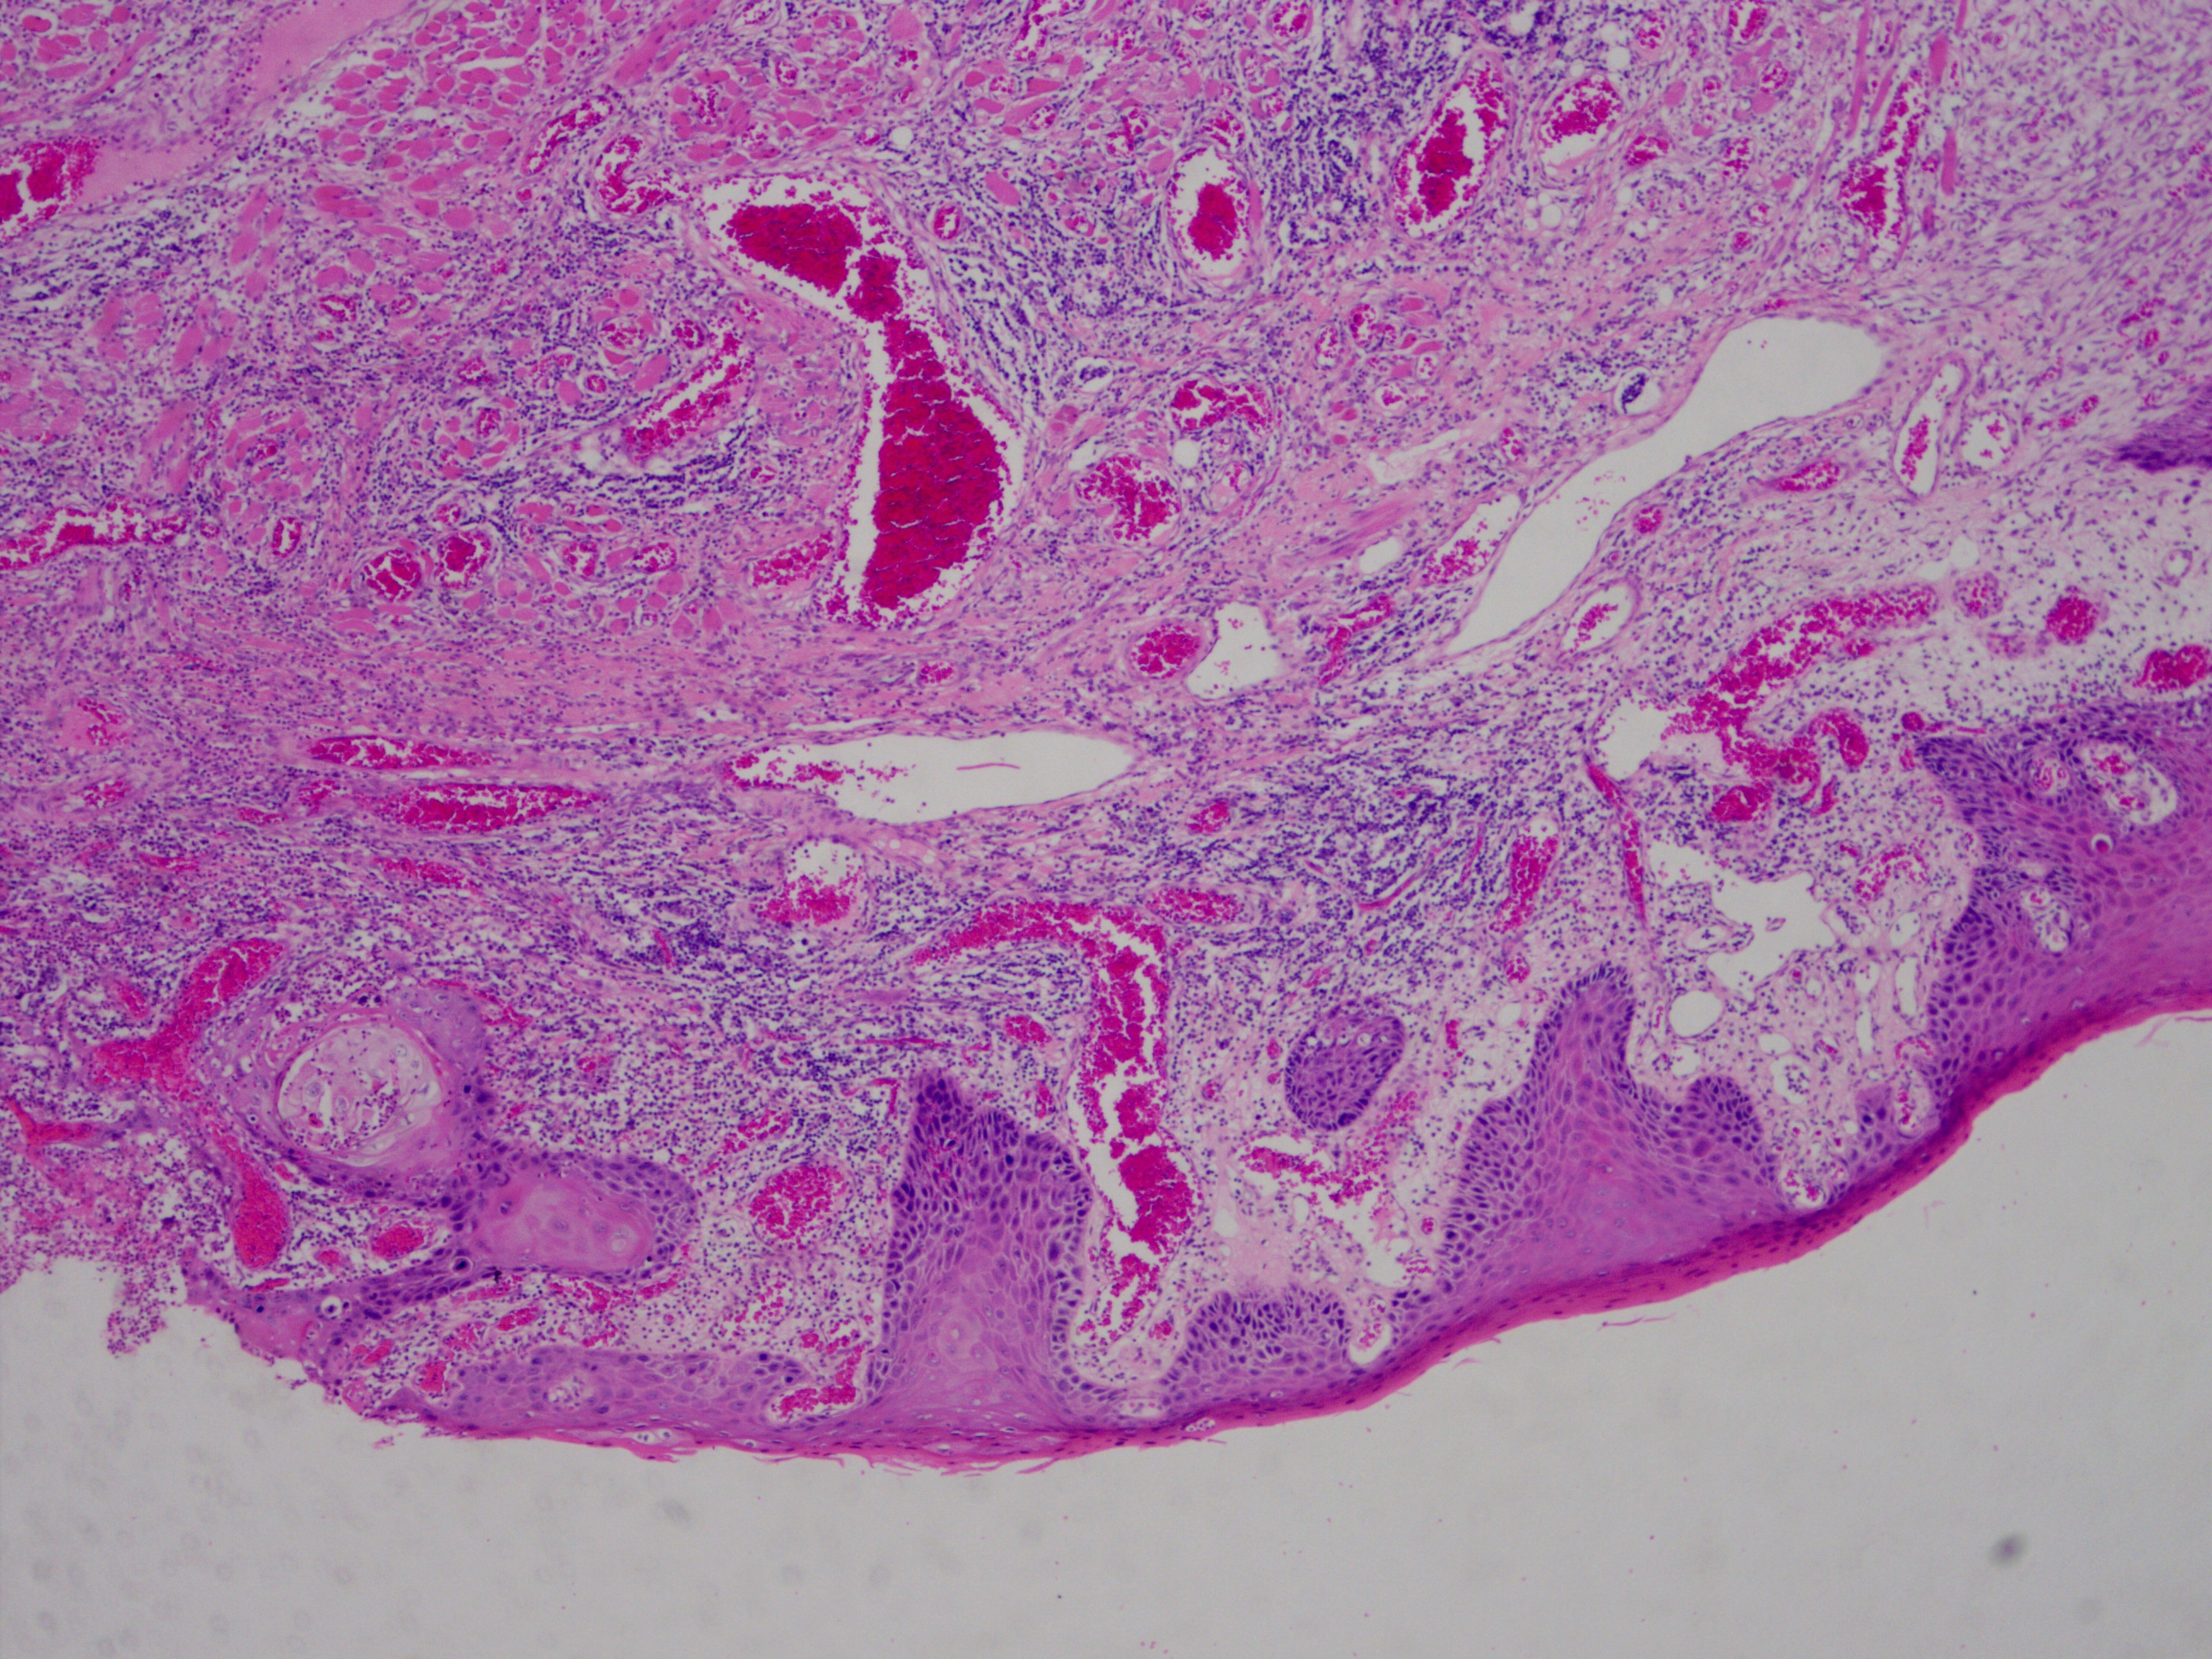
(H&E, original magnification x40)
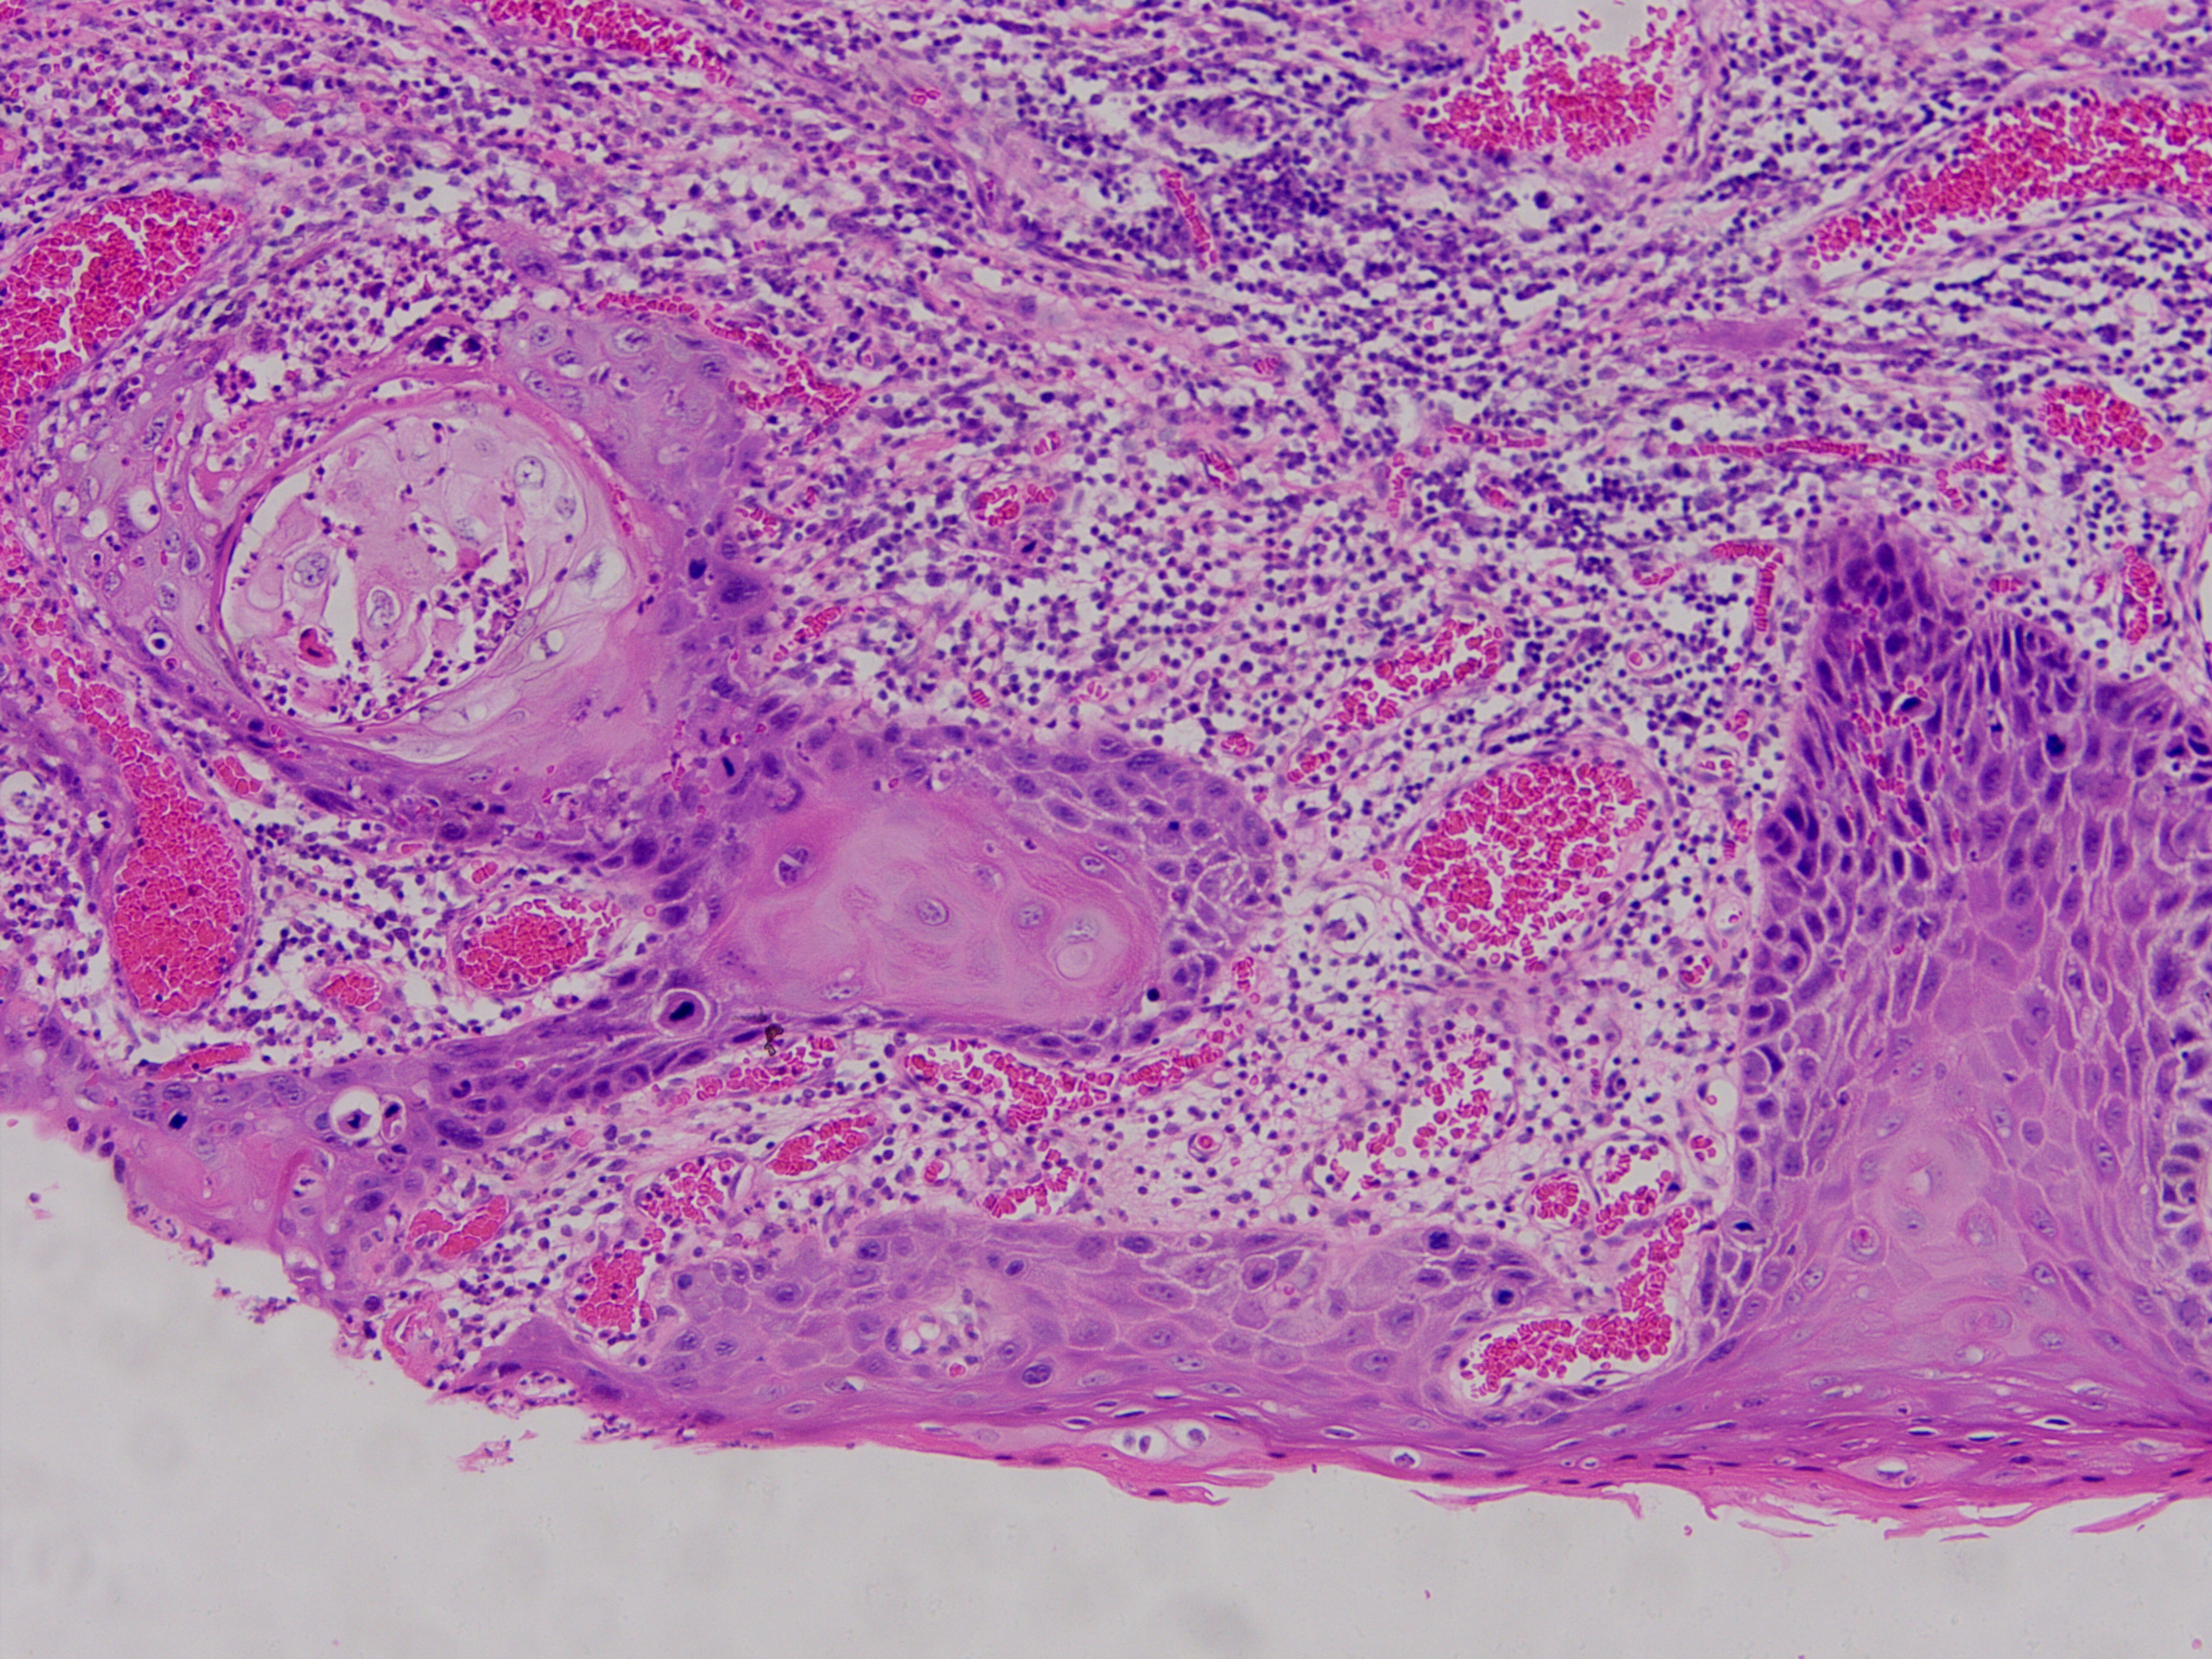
(H&E, original magnification x100)
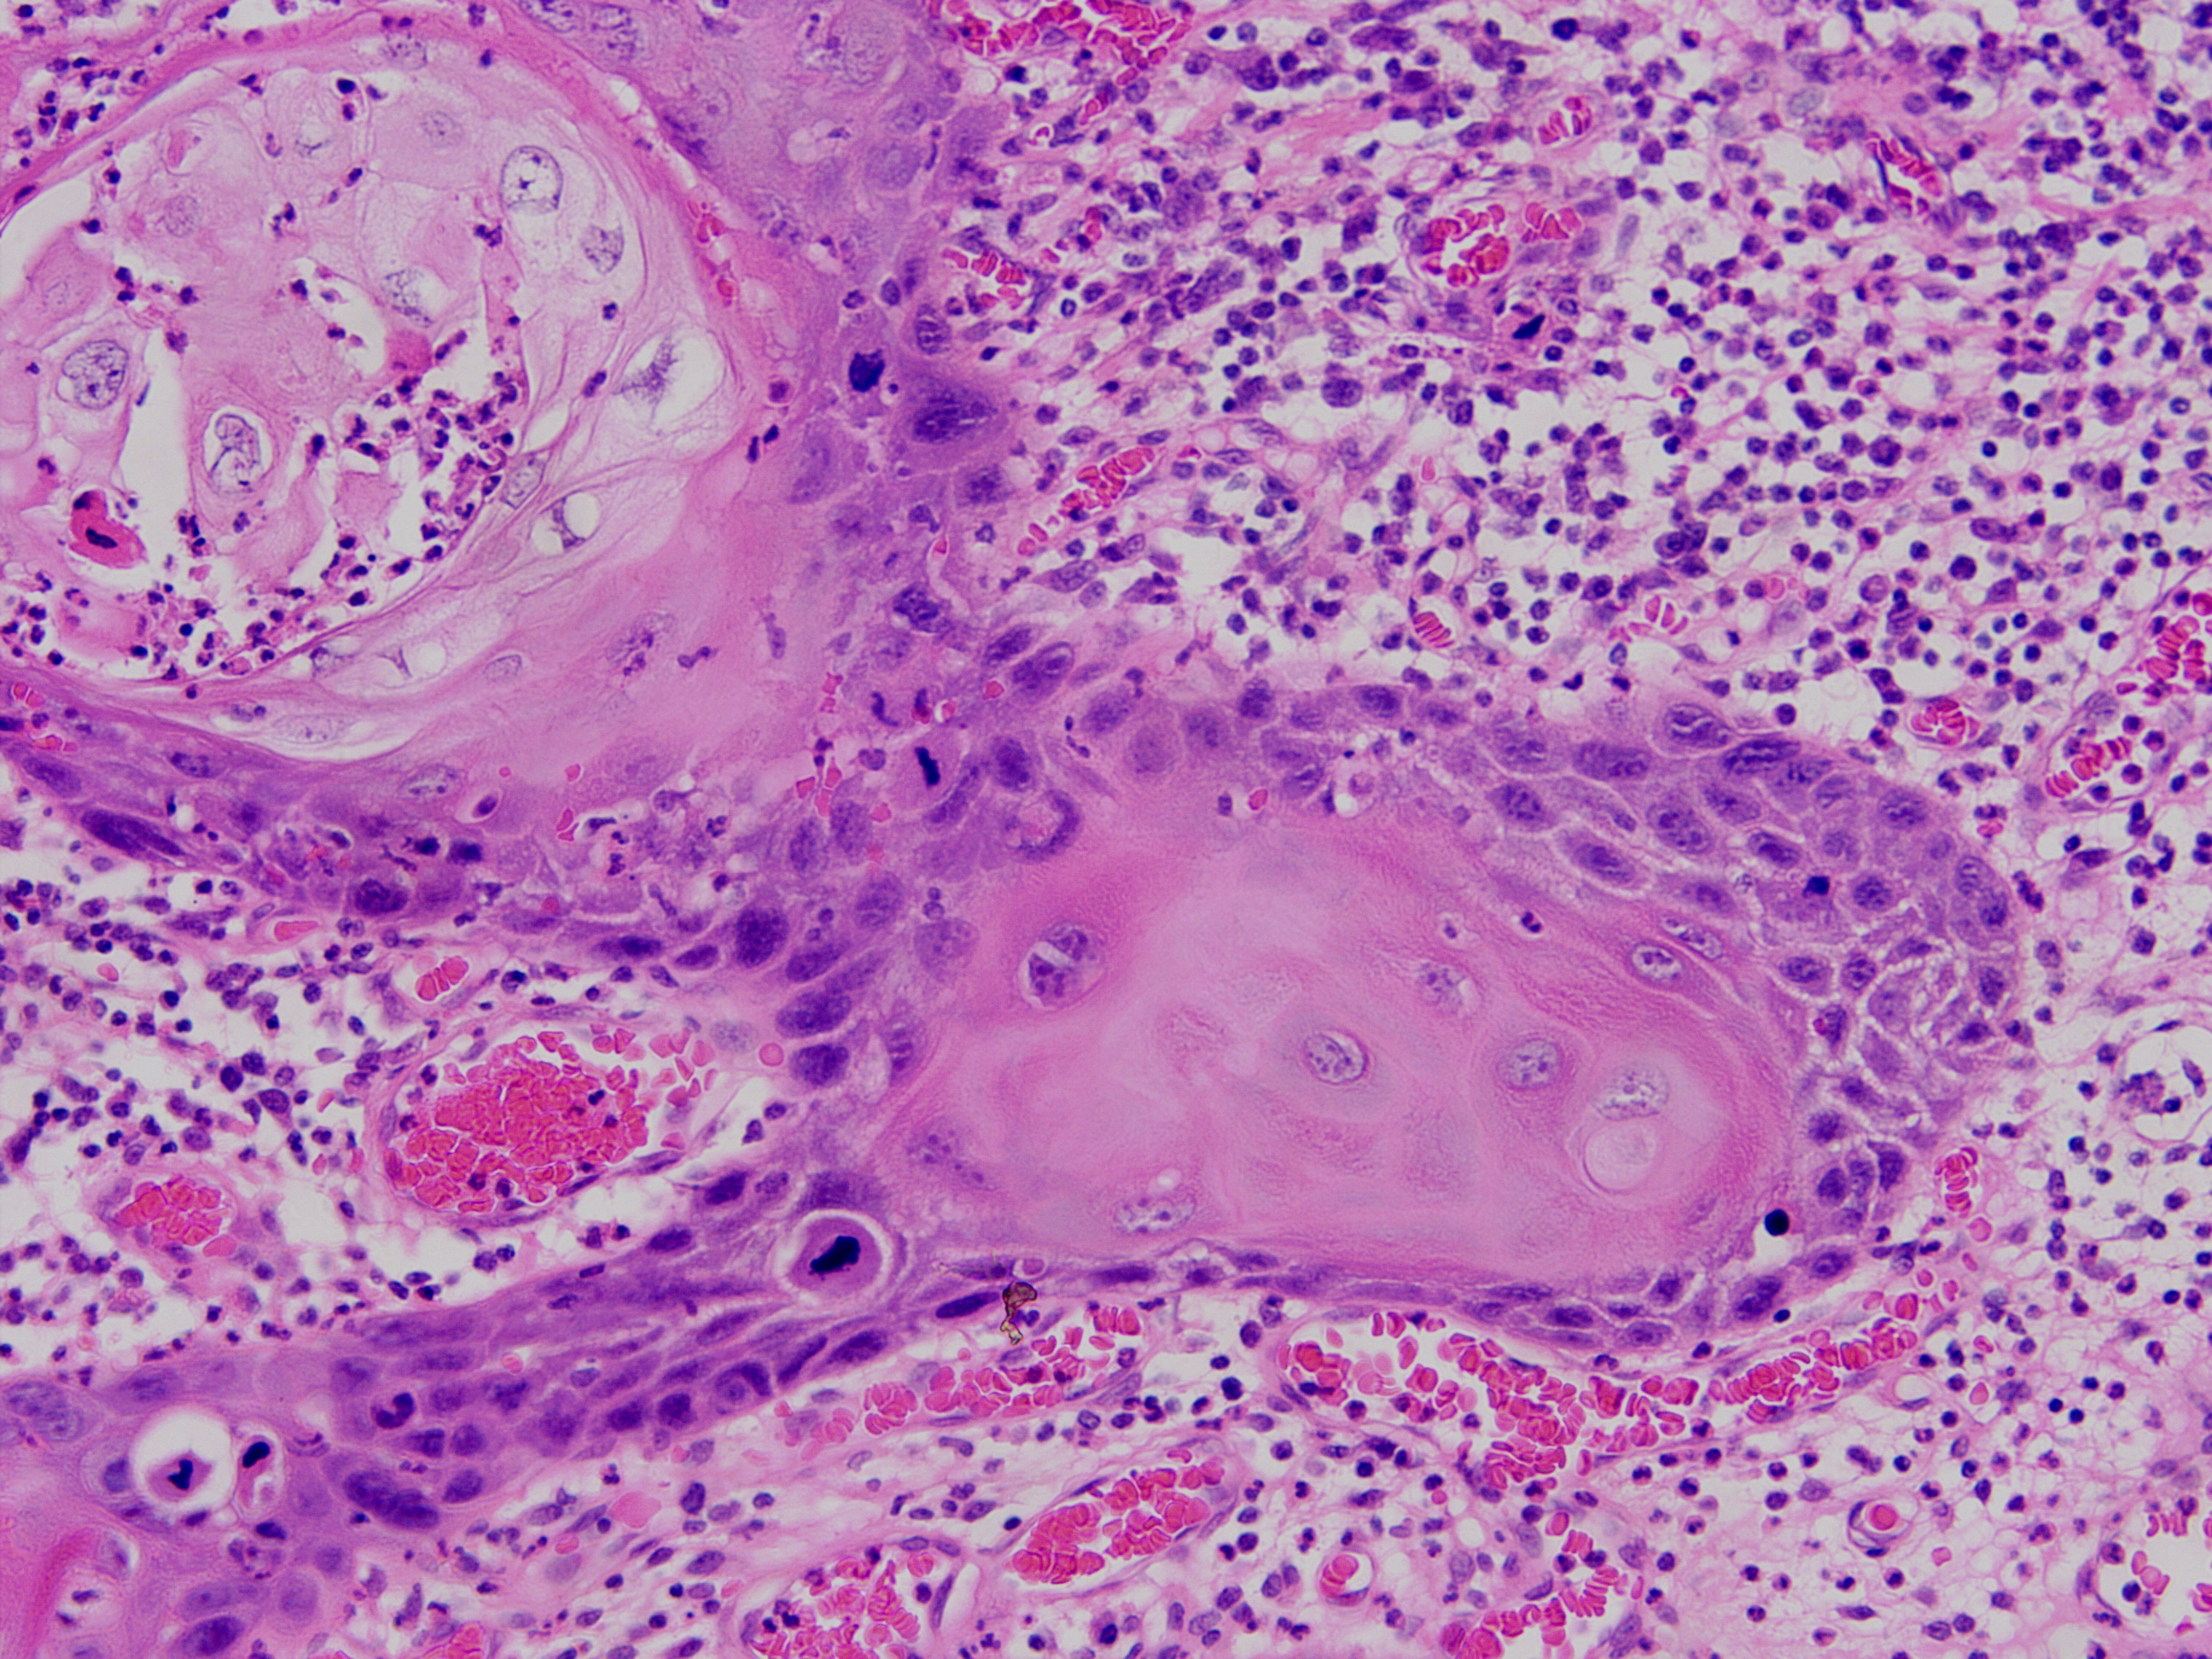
(H&E, original magnification x200)
Light microscopy, hematoxylin and eosin stain, tissue from the tongue. In view is the lesion.
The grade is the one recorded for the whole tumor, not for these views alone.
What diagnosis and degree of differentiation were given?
Squamous cell carcinoma (SCC), well differentiated.